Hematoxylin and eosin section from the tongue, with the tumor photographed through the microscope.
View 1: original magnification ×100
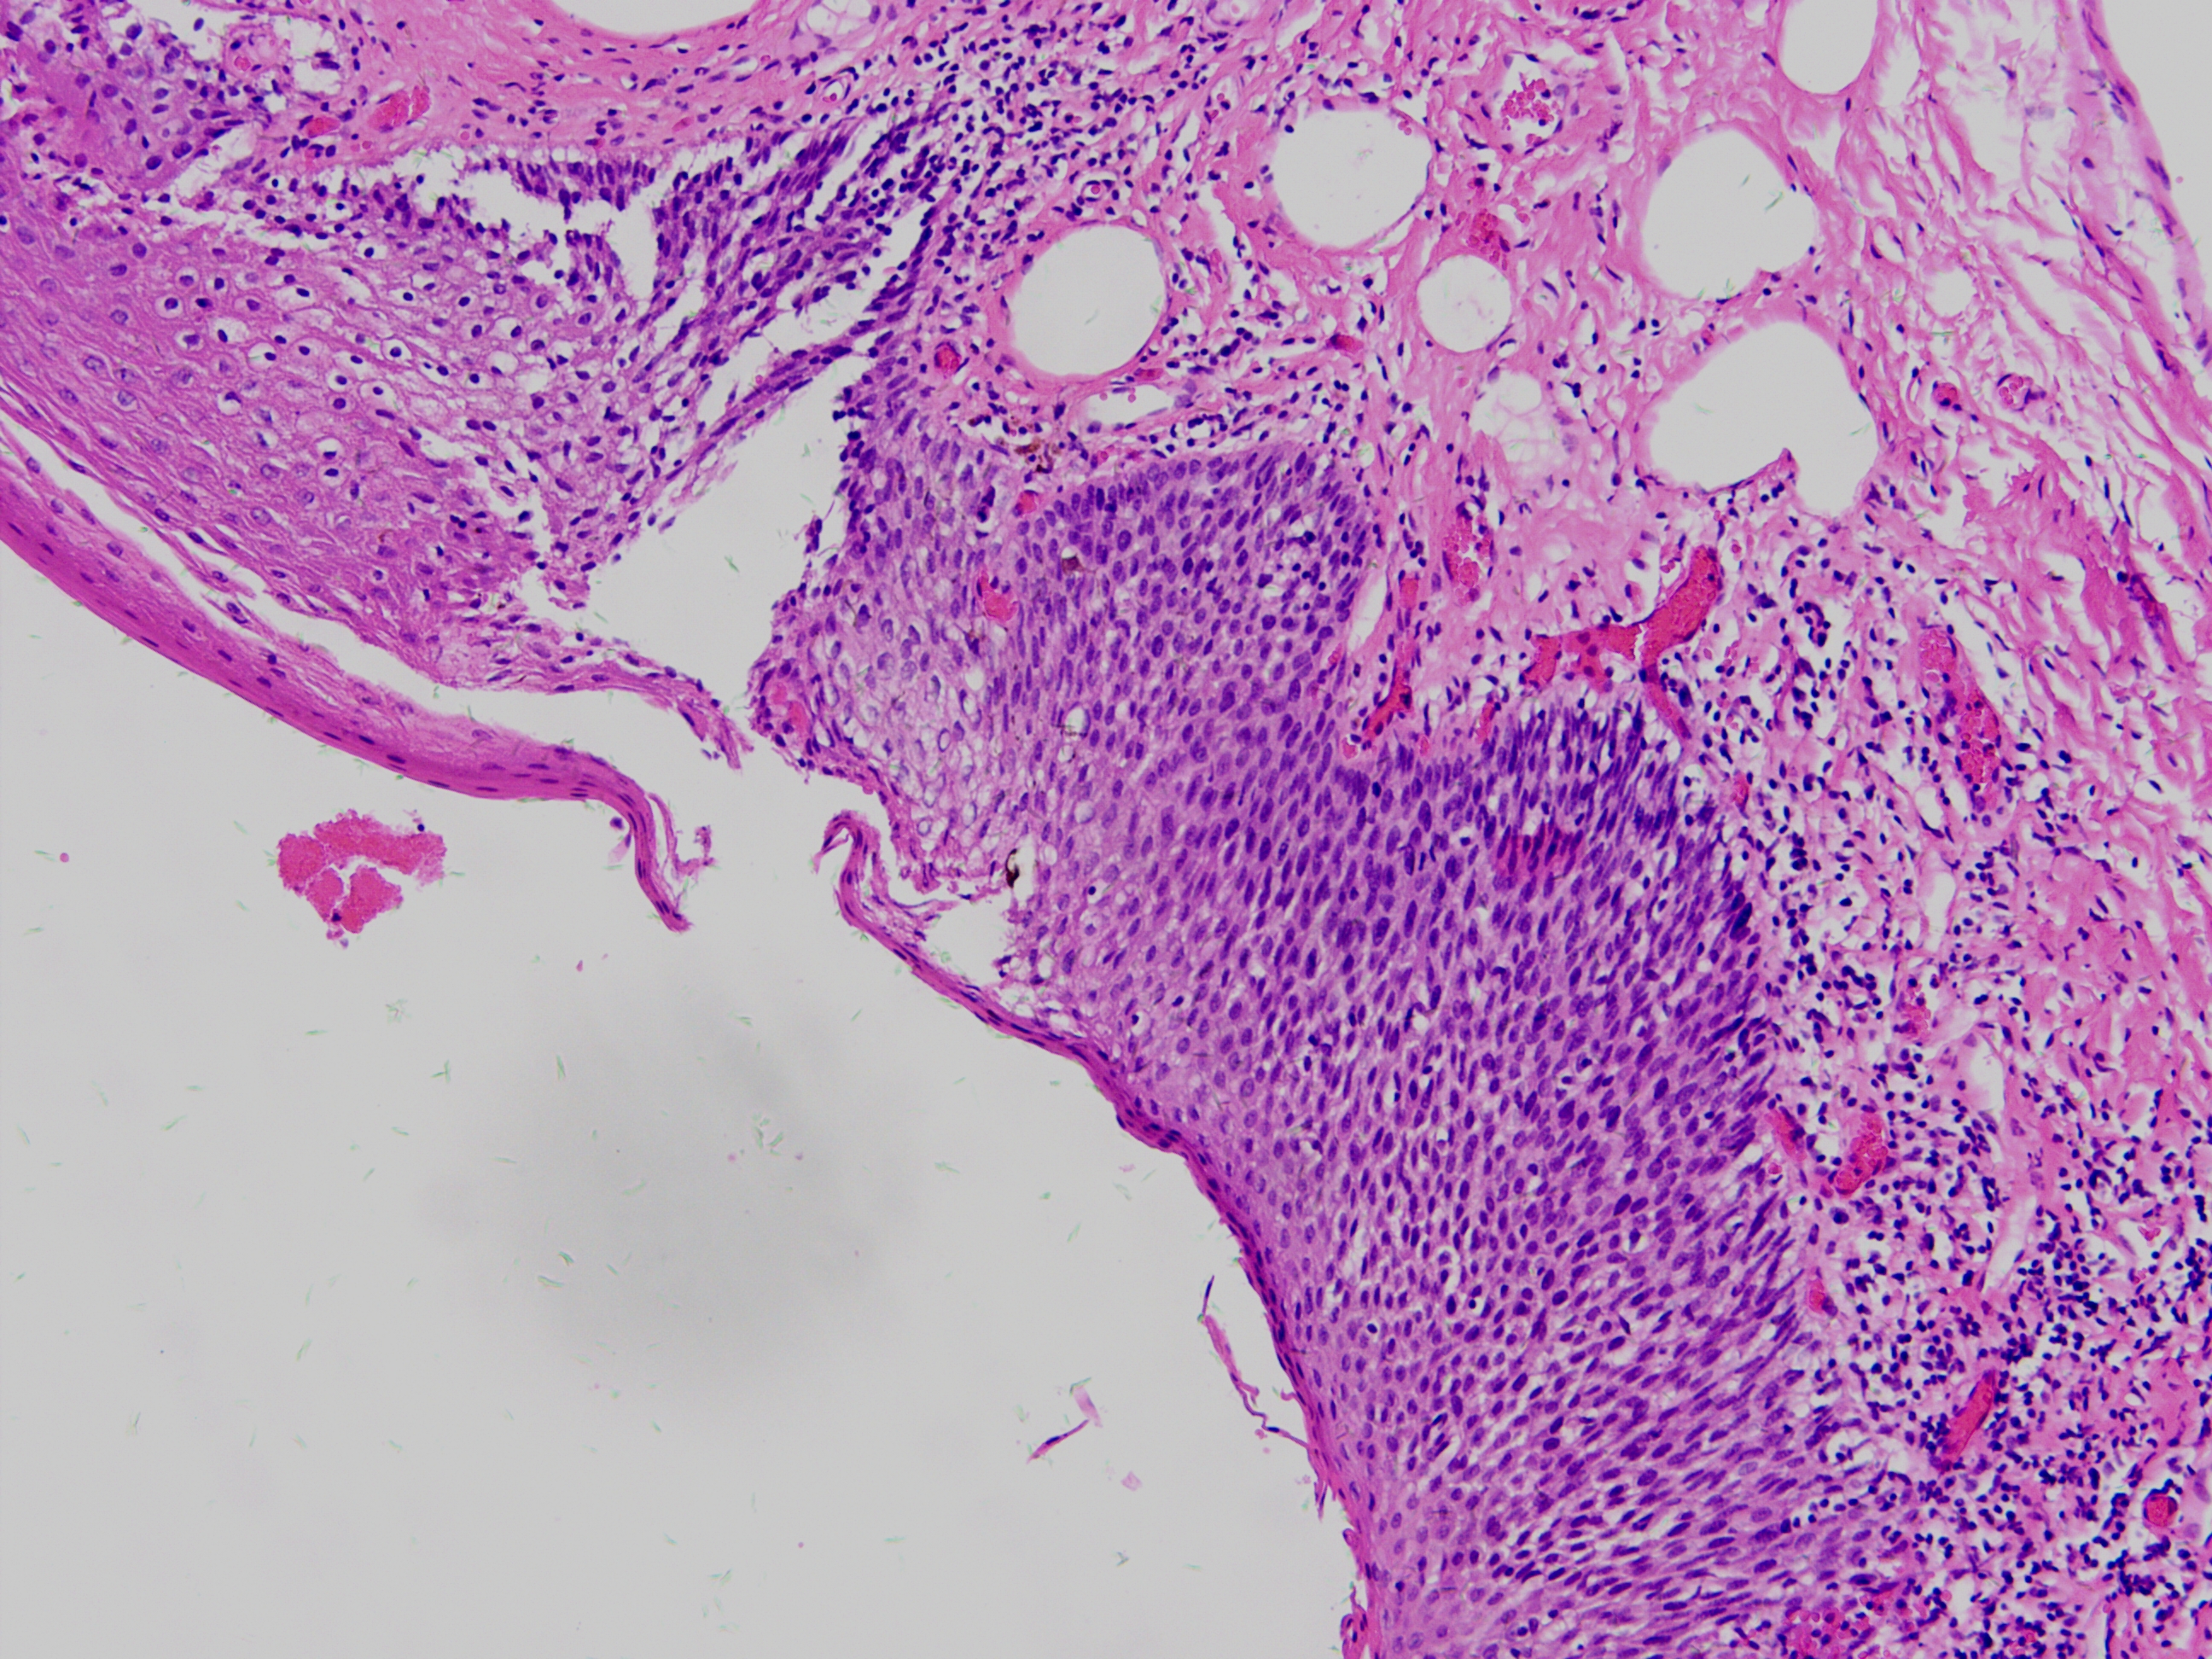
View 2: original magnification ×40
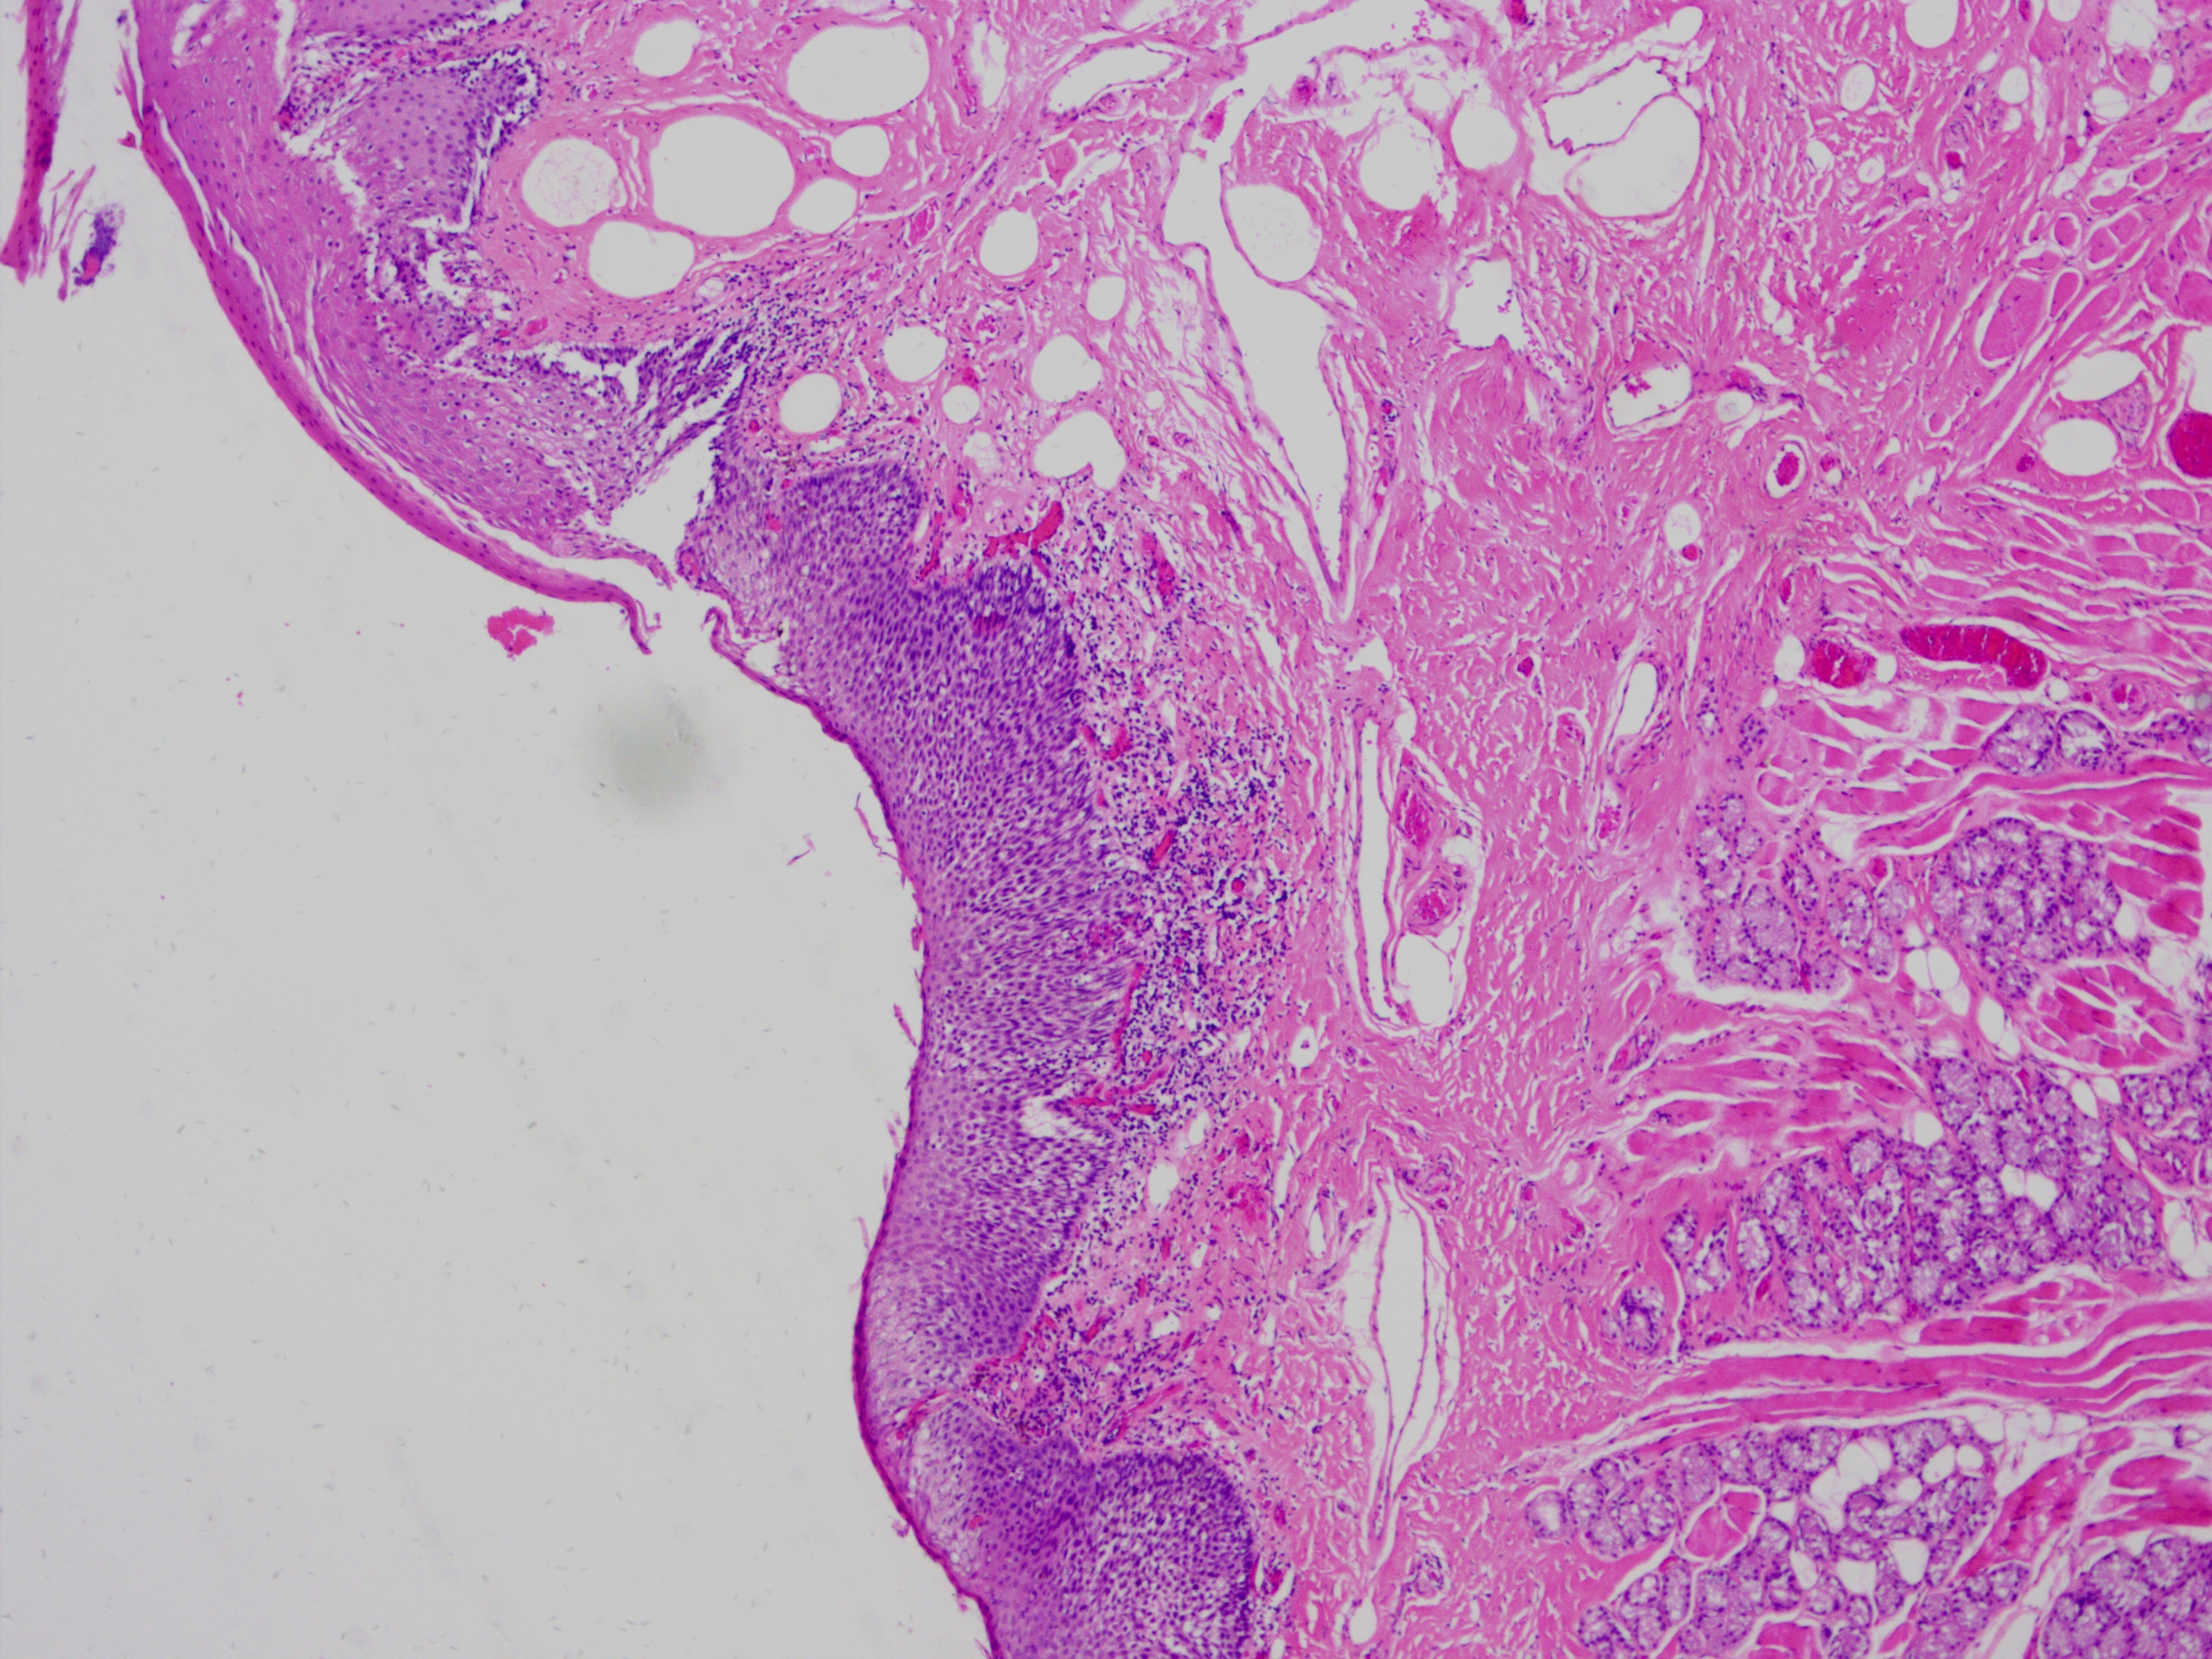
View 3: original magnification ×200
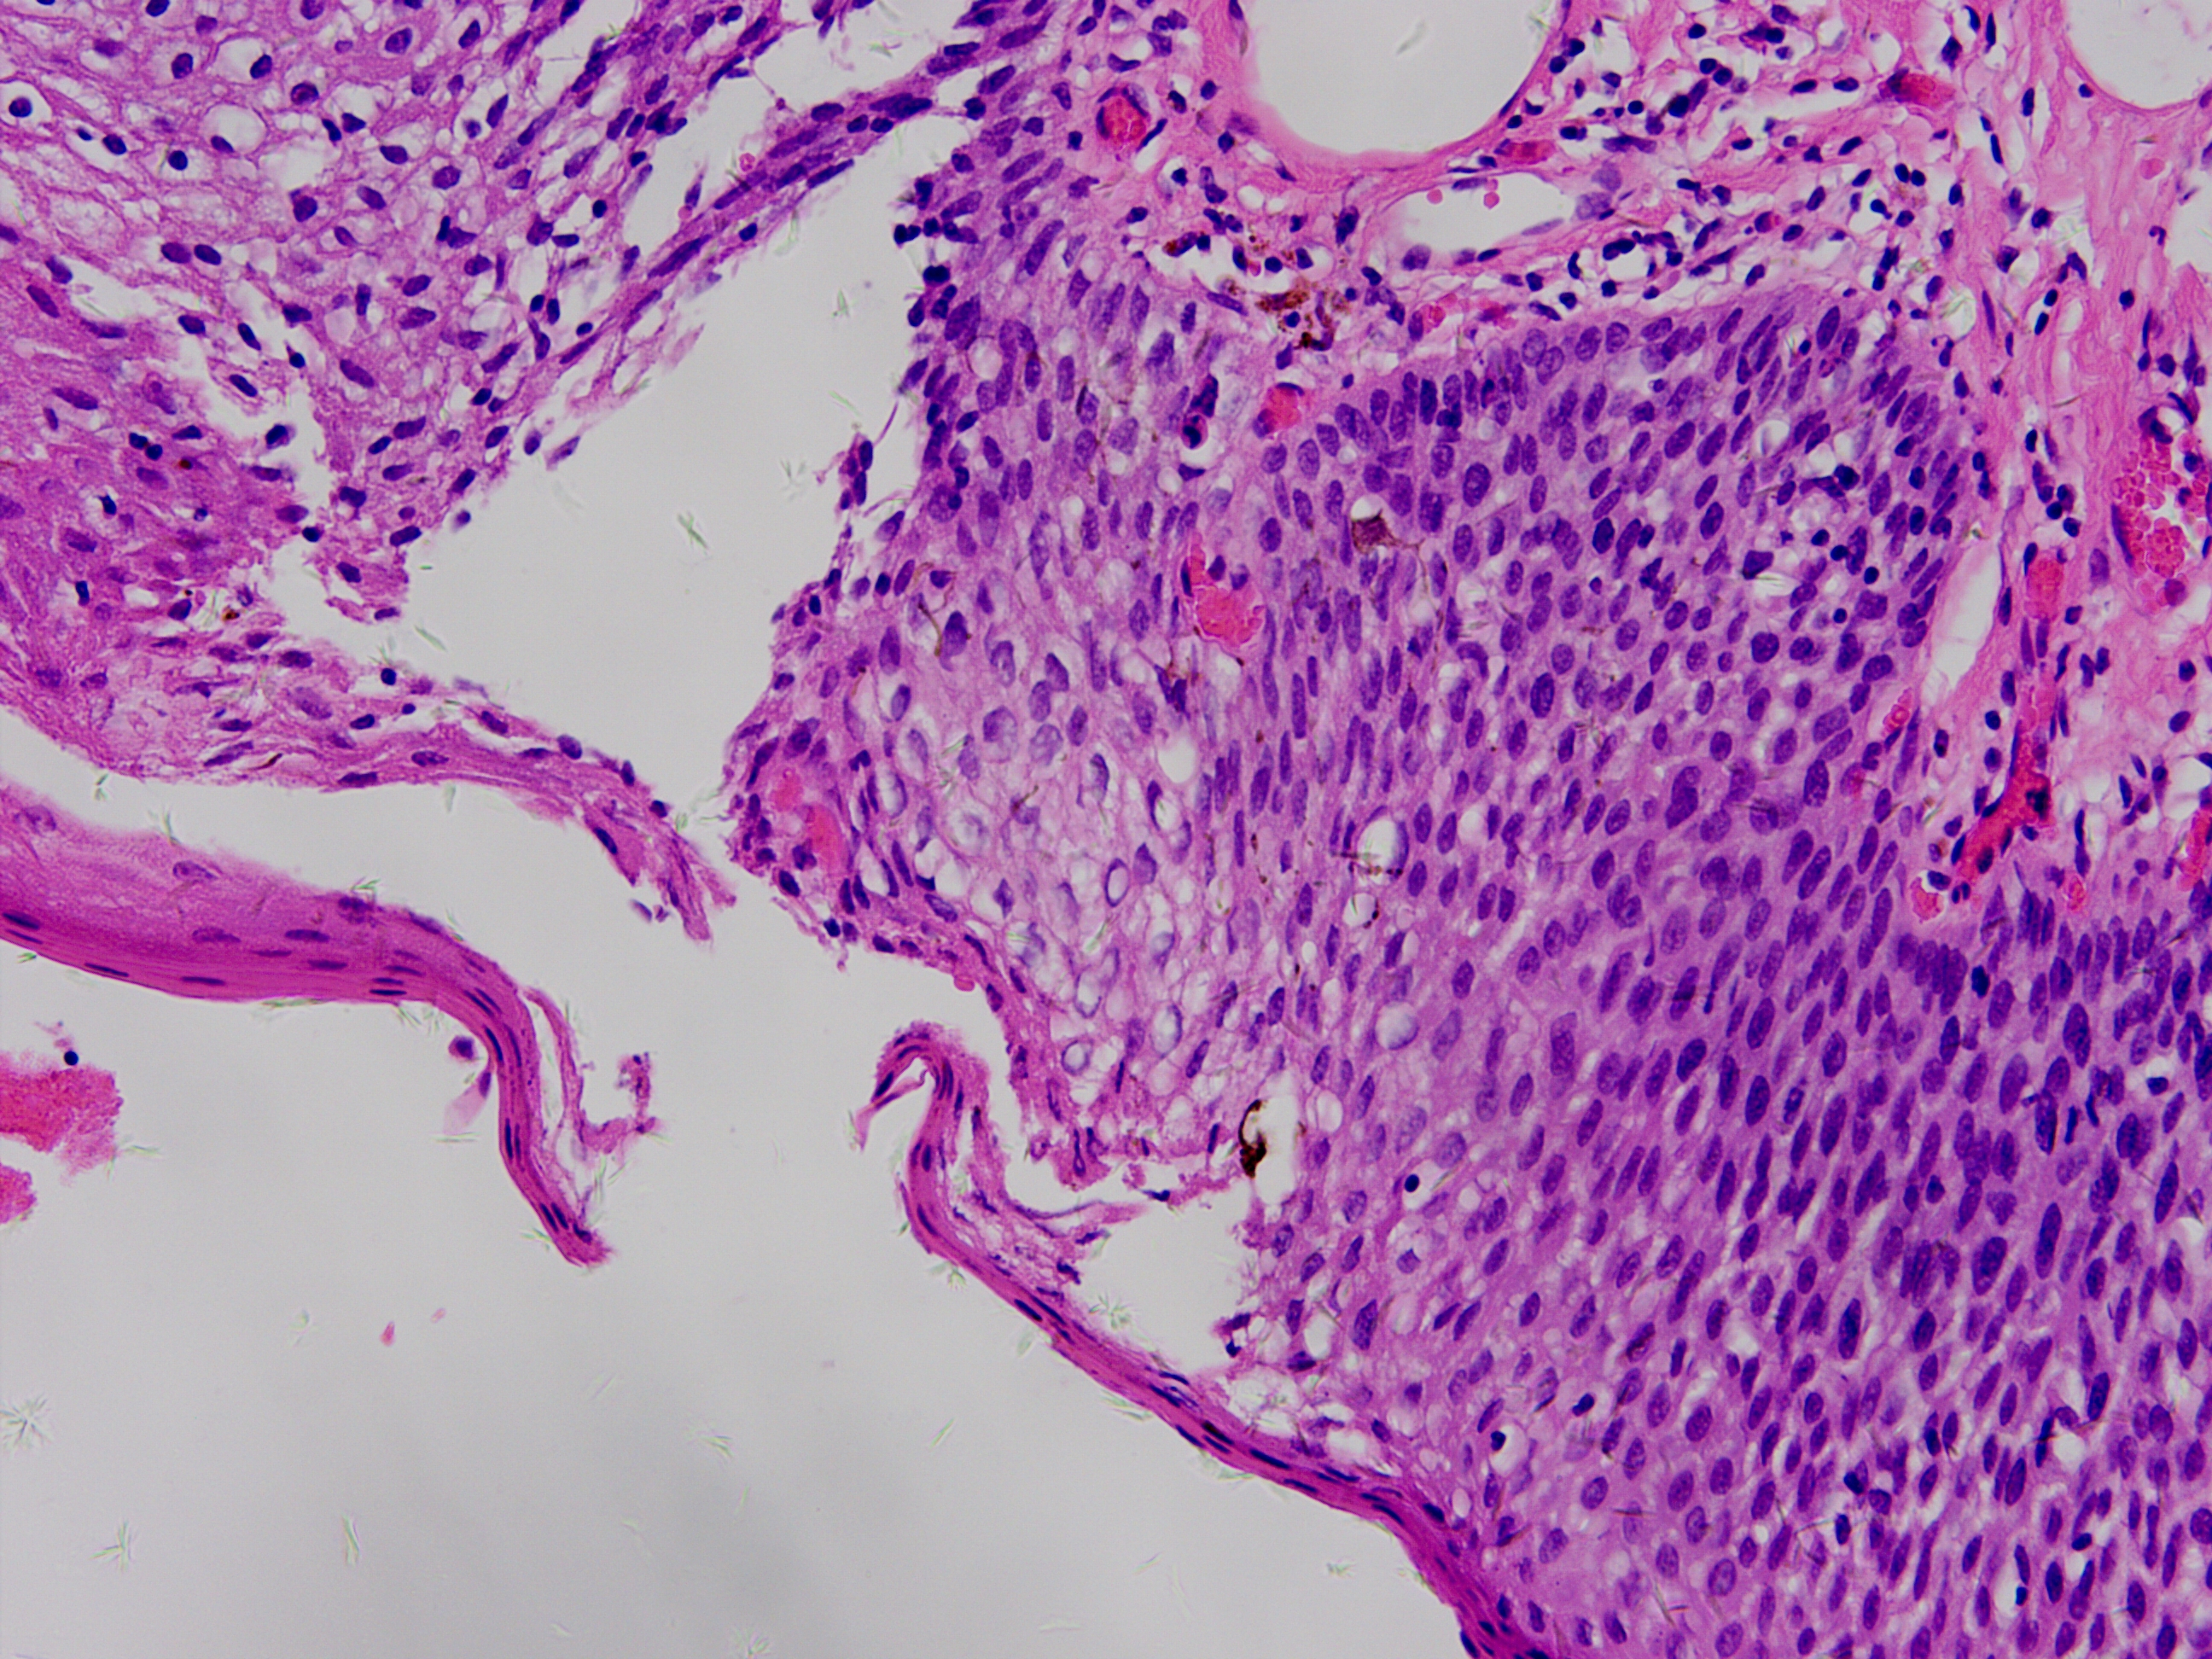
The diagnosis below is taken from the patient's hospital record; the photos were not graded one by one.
Diagnosis: squamous cell carcinoma
Histologic grade: well differentiated